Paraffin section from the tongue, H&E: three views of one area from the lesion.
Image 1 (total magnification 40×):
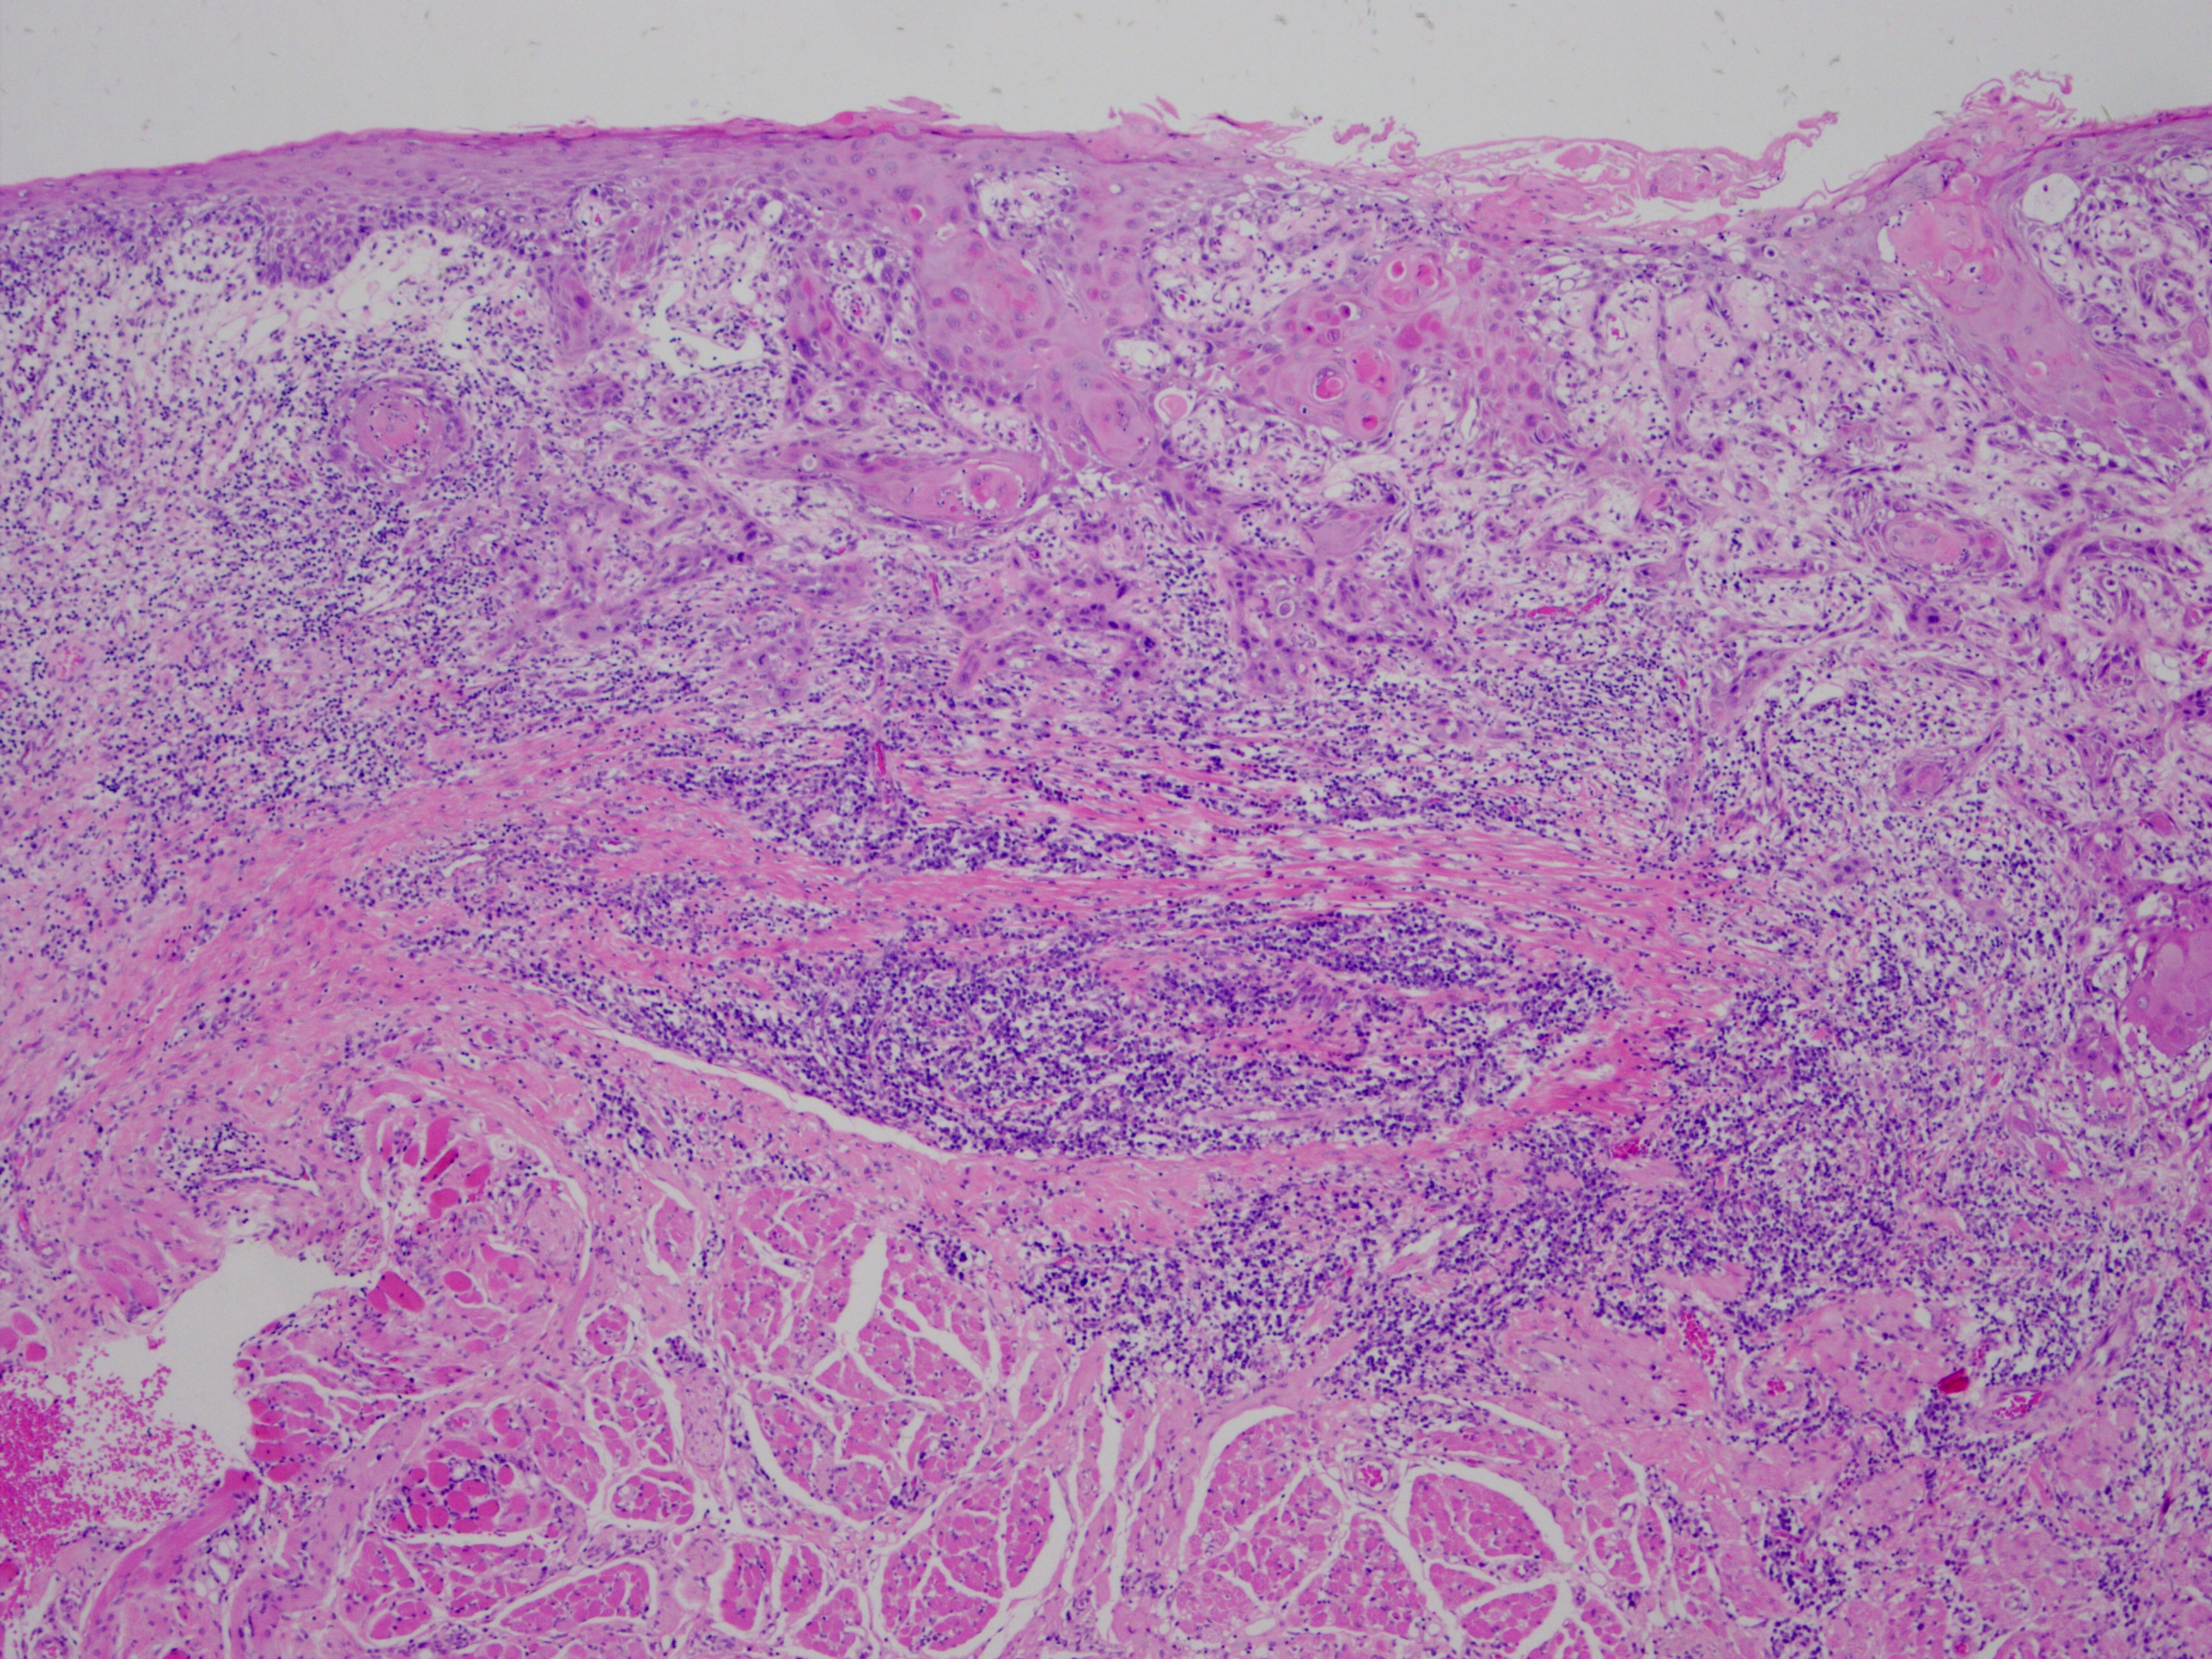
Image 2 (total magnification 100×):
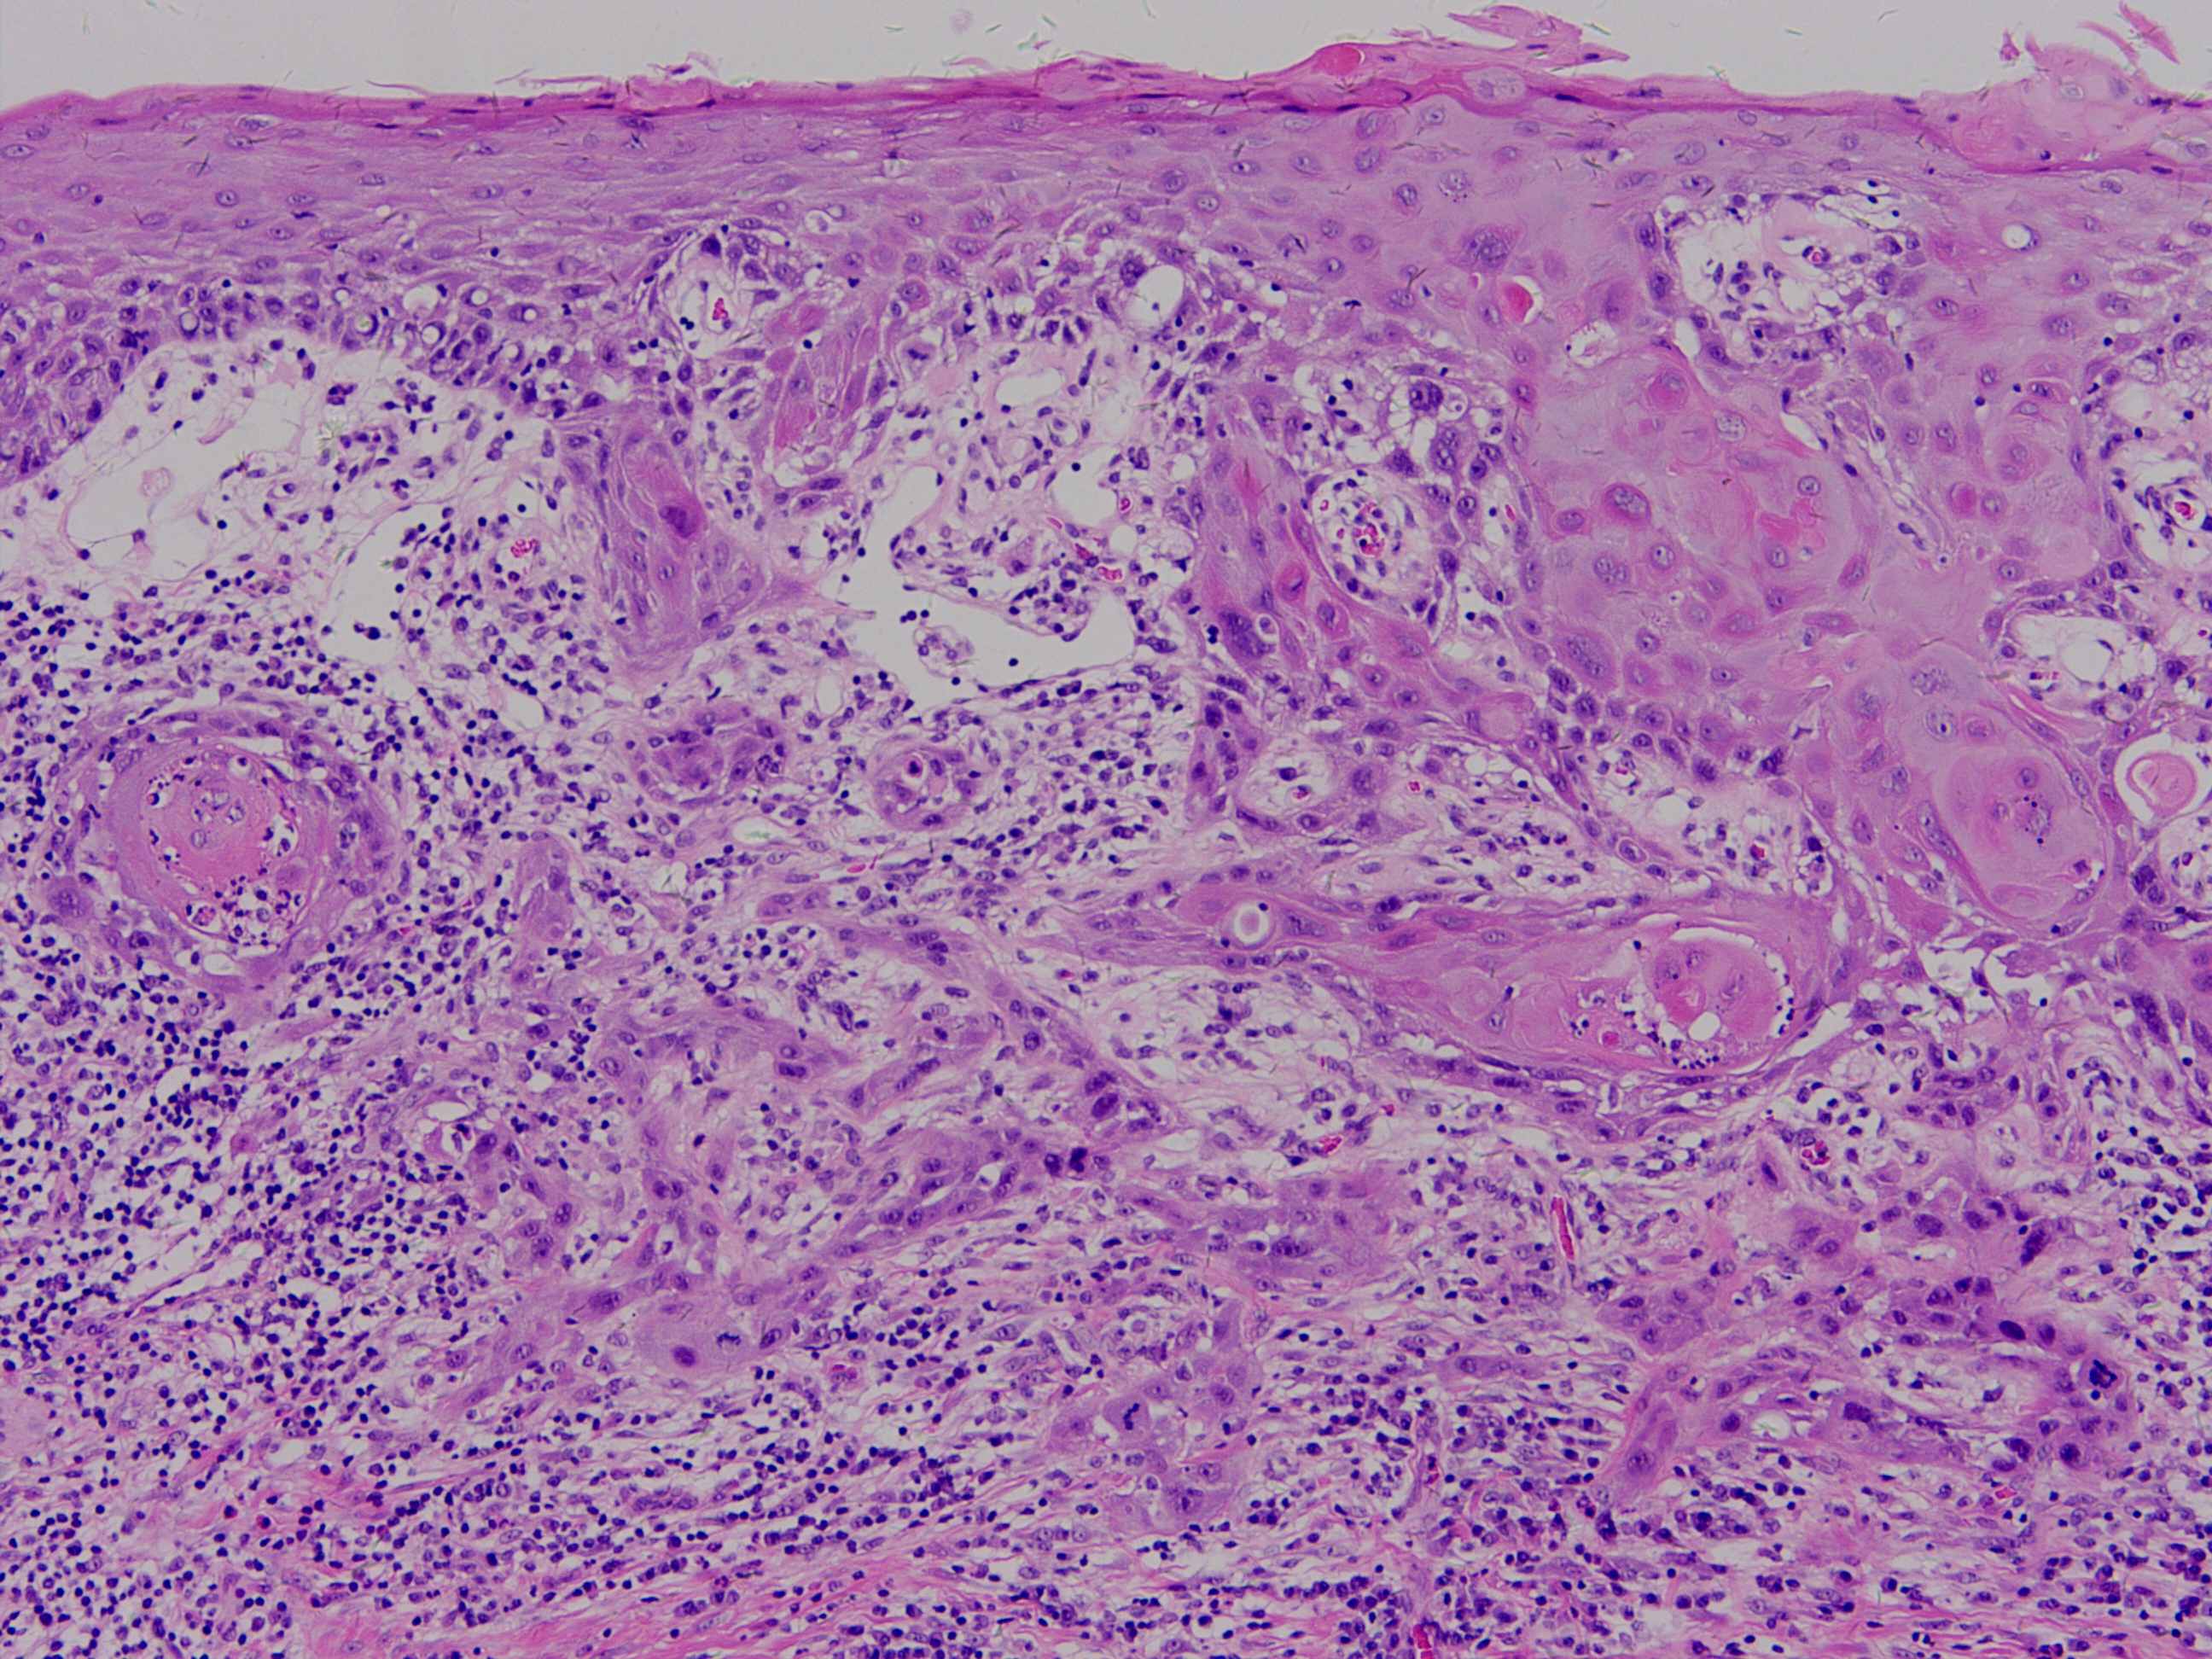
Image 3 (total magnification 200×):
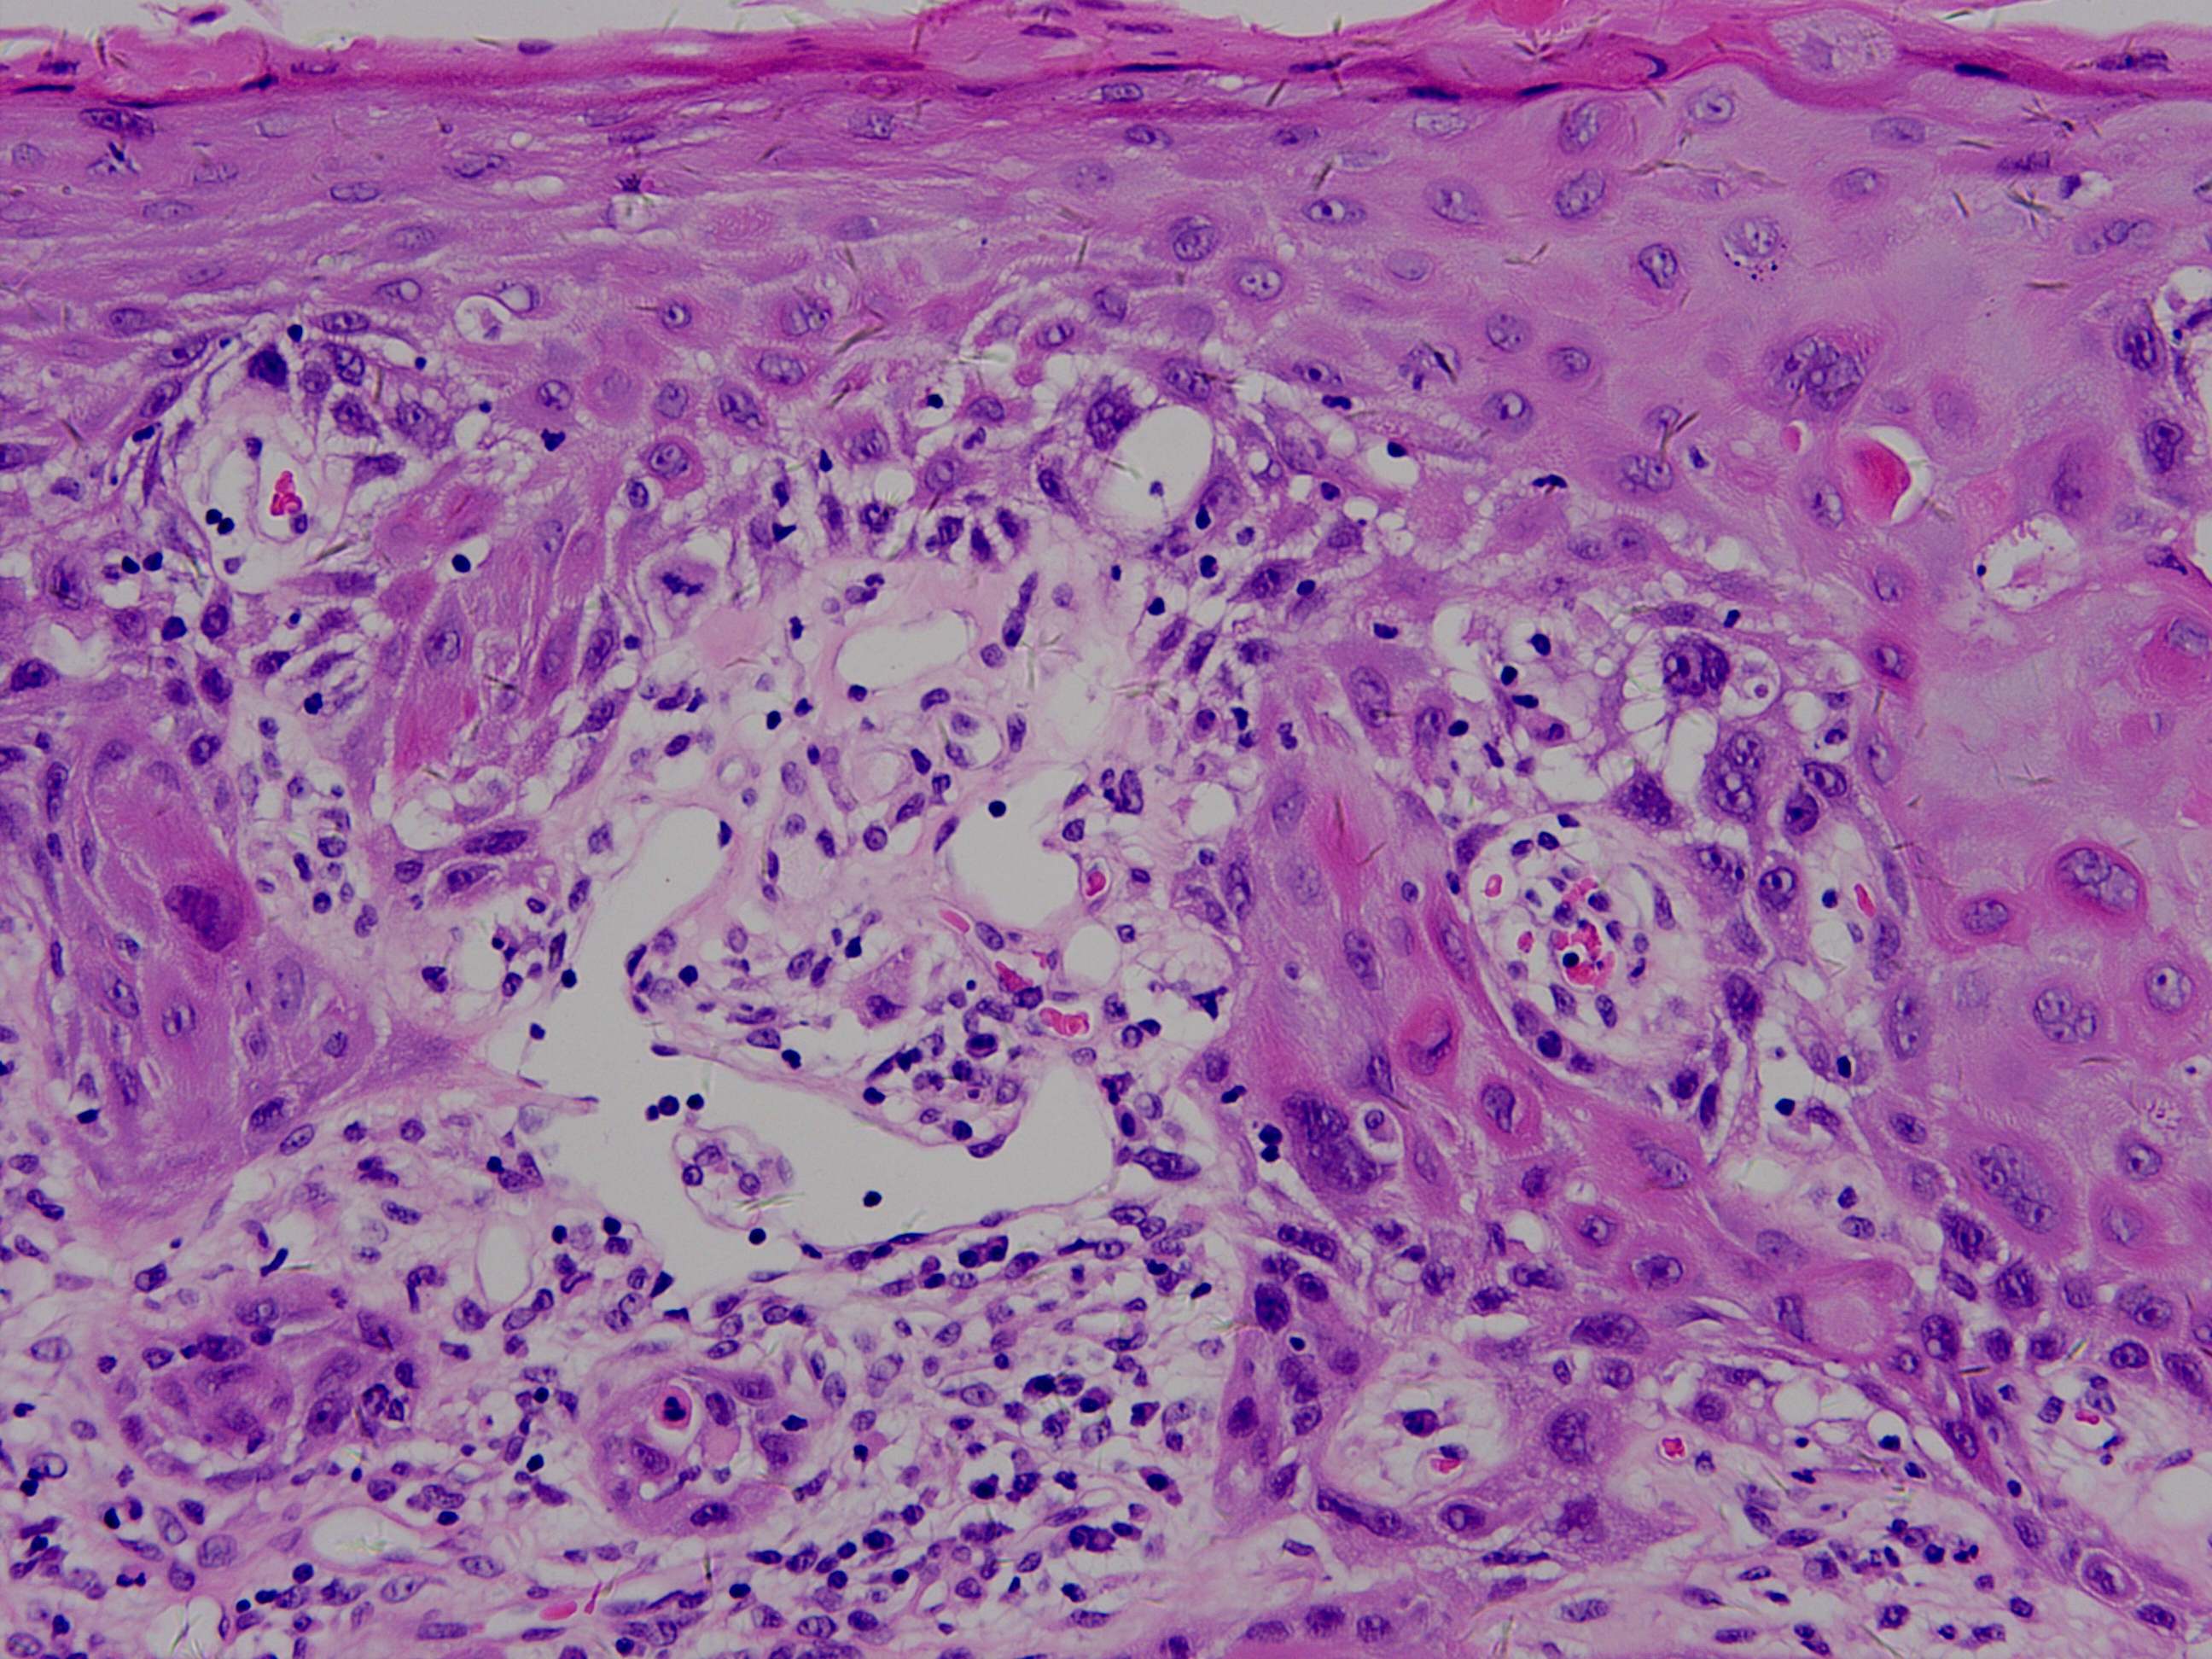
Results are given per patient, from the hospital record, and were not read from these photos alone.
The diagnosis is oral squamous cell carcinoma, moderately differentiated. The record does not list perineural invasion, vascular invasion or regional lymph node metastasis. The surgical margin was recorded as negative.